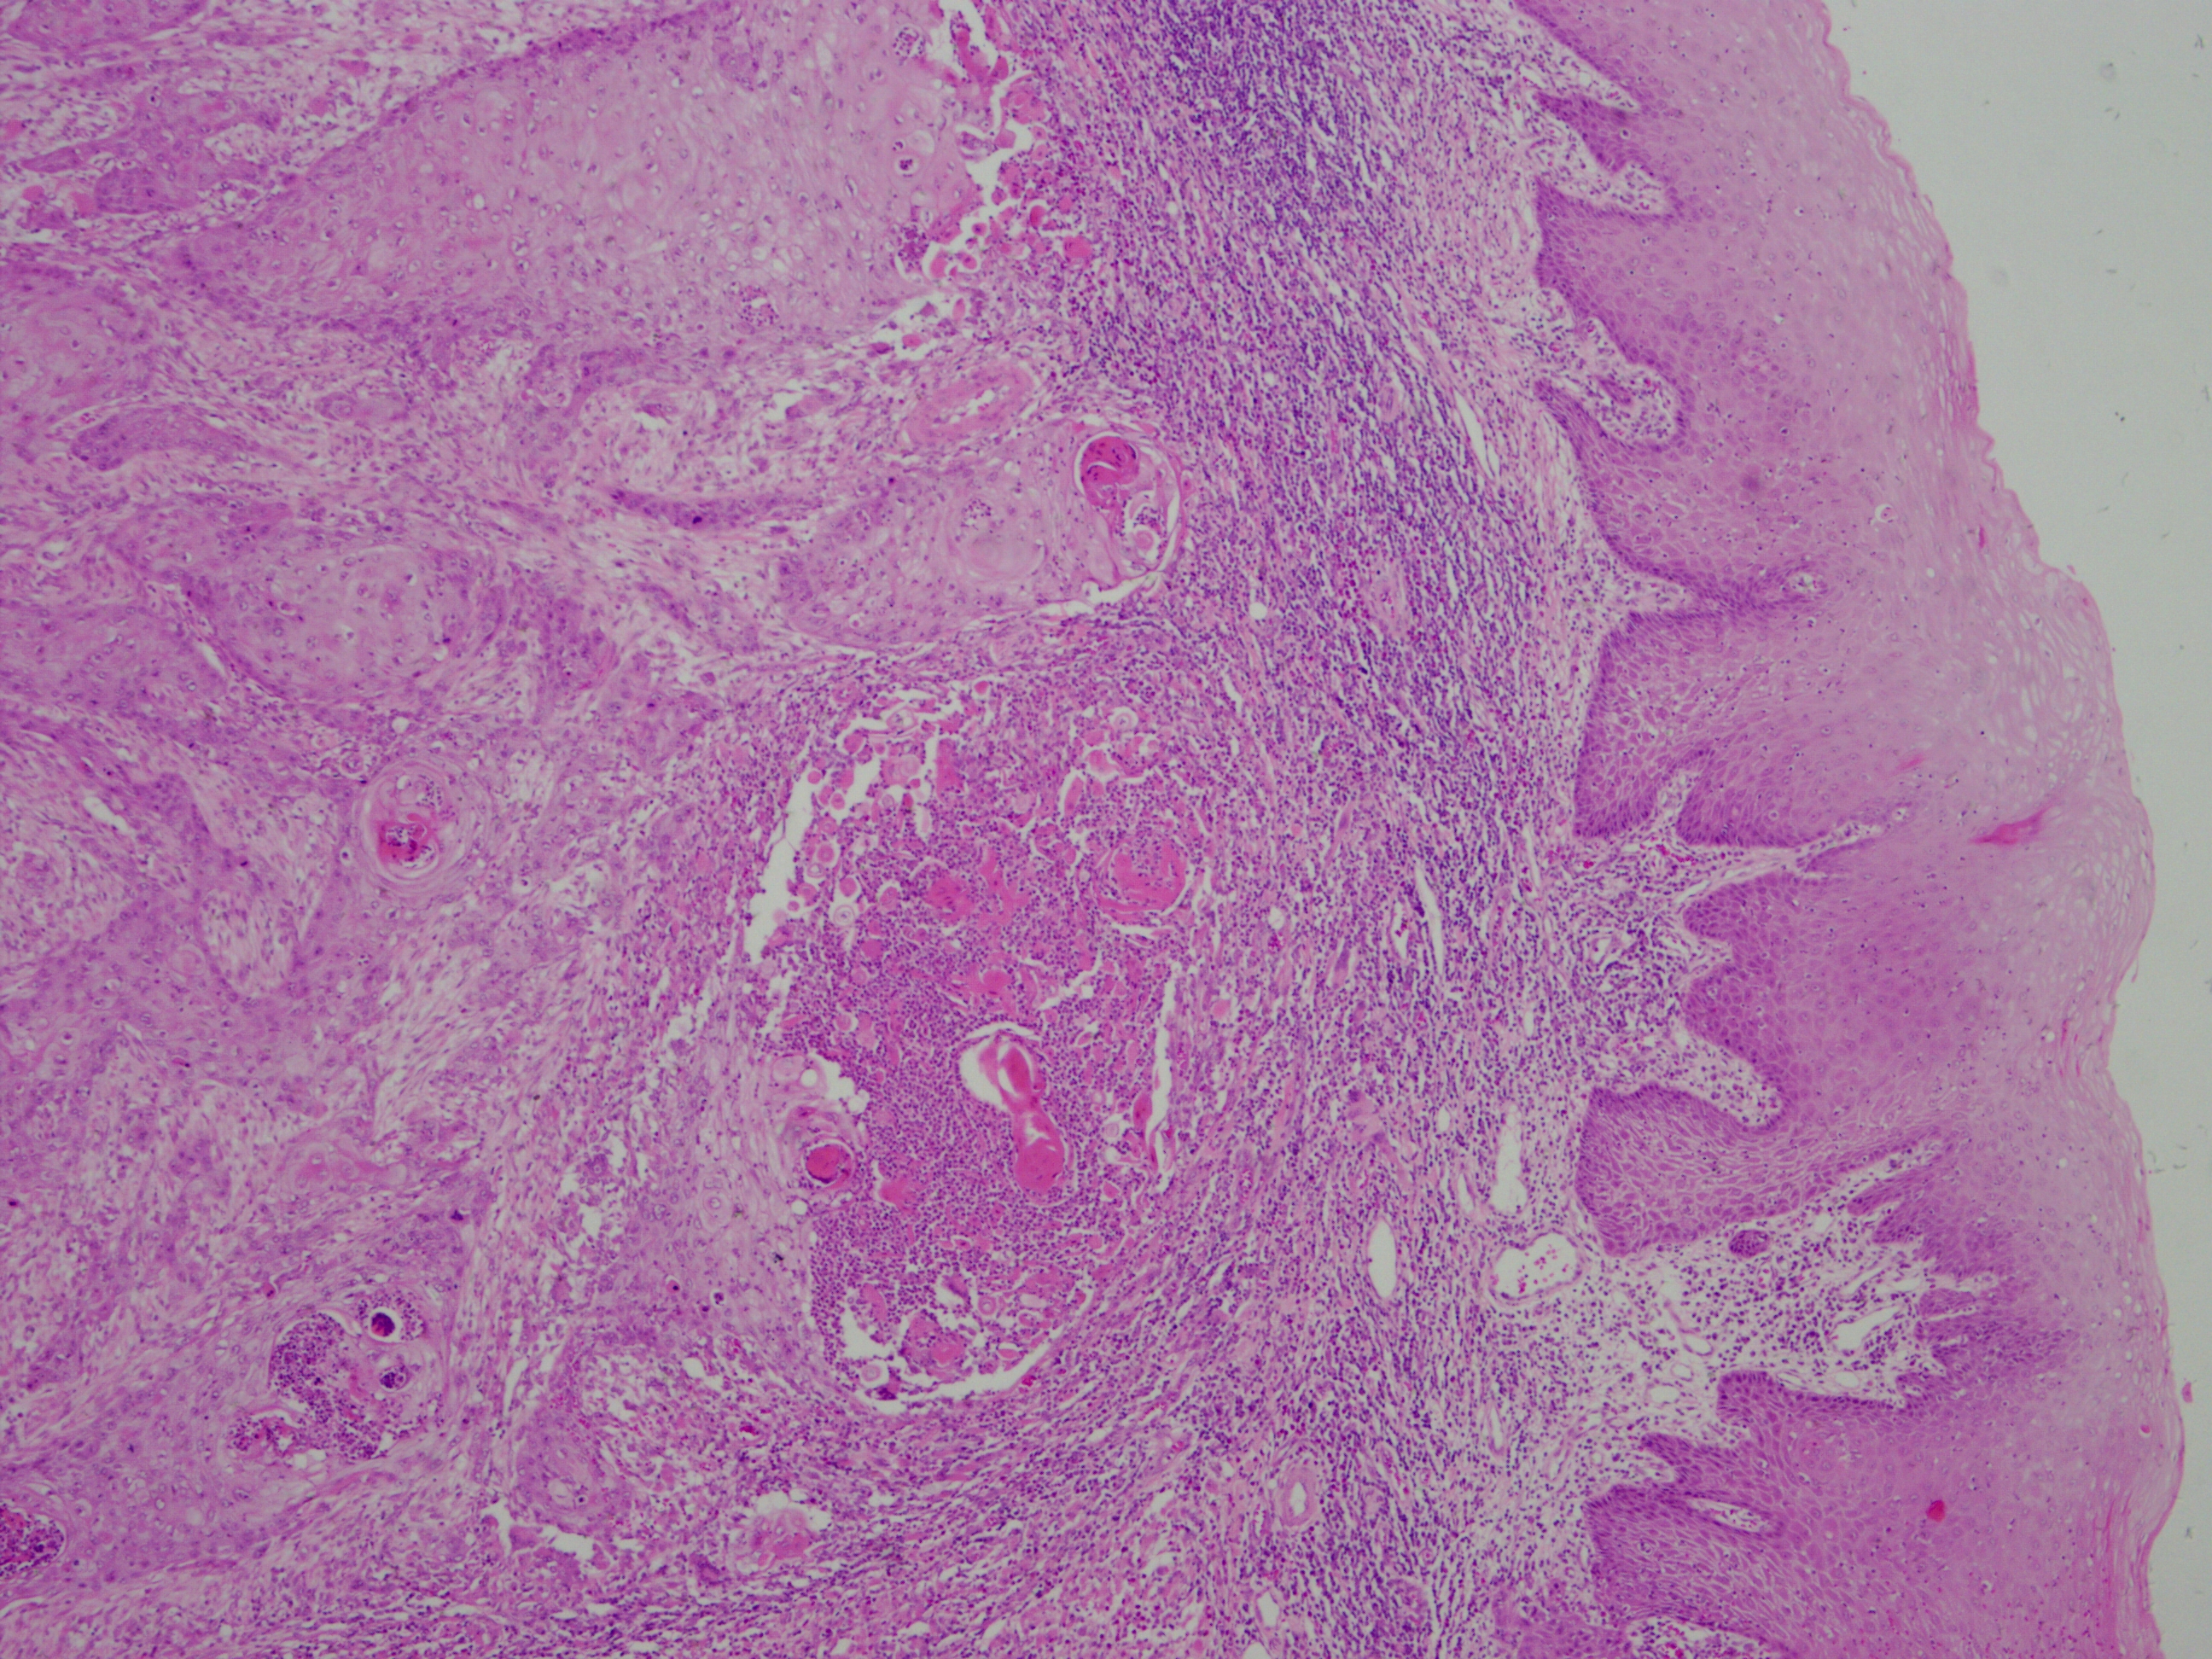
Image 1: H&E stain, original magnification x40.
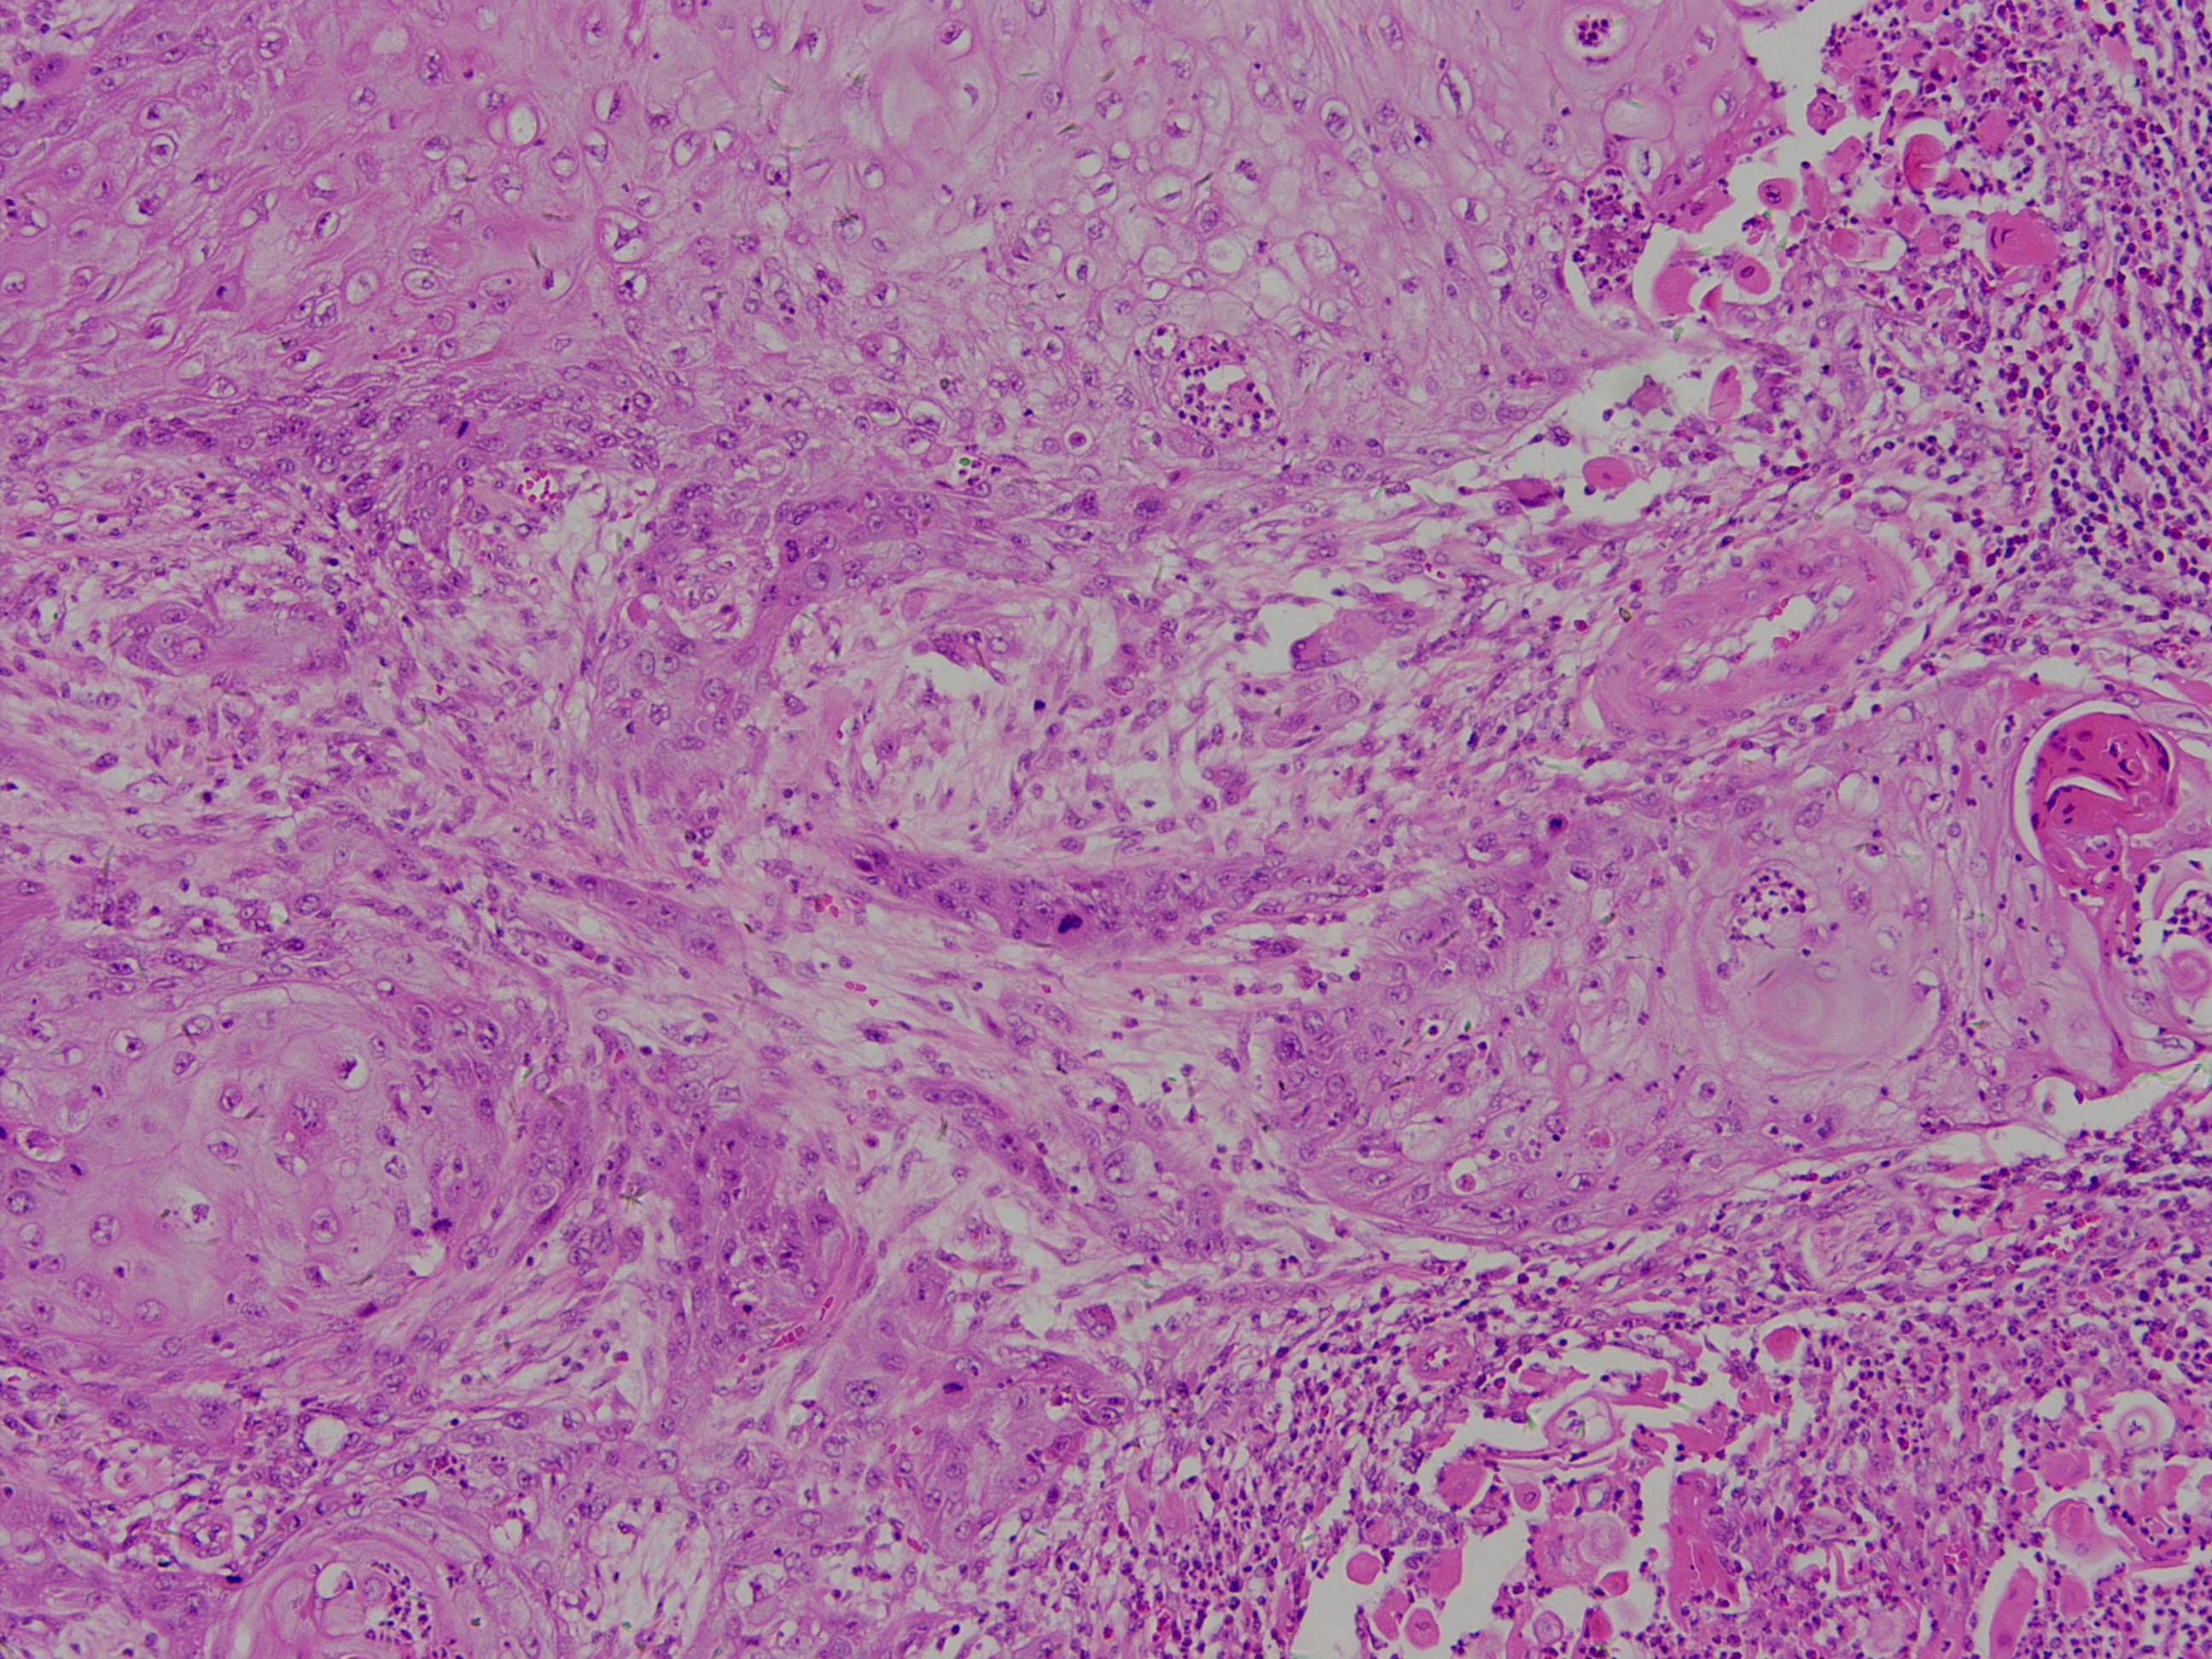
Image 2: H&E stain, original magnification x100.
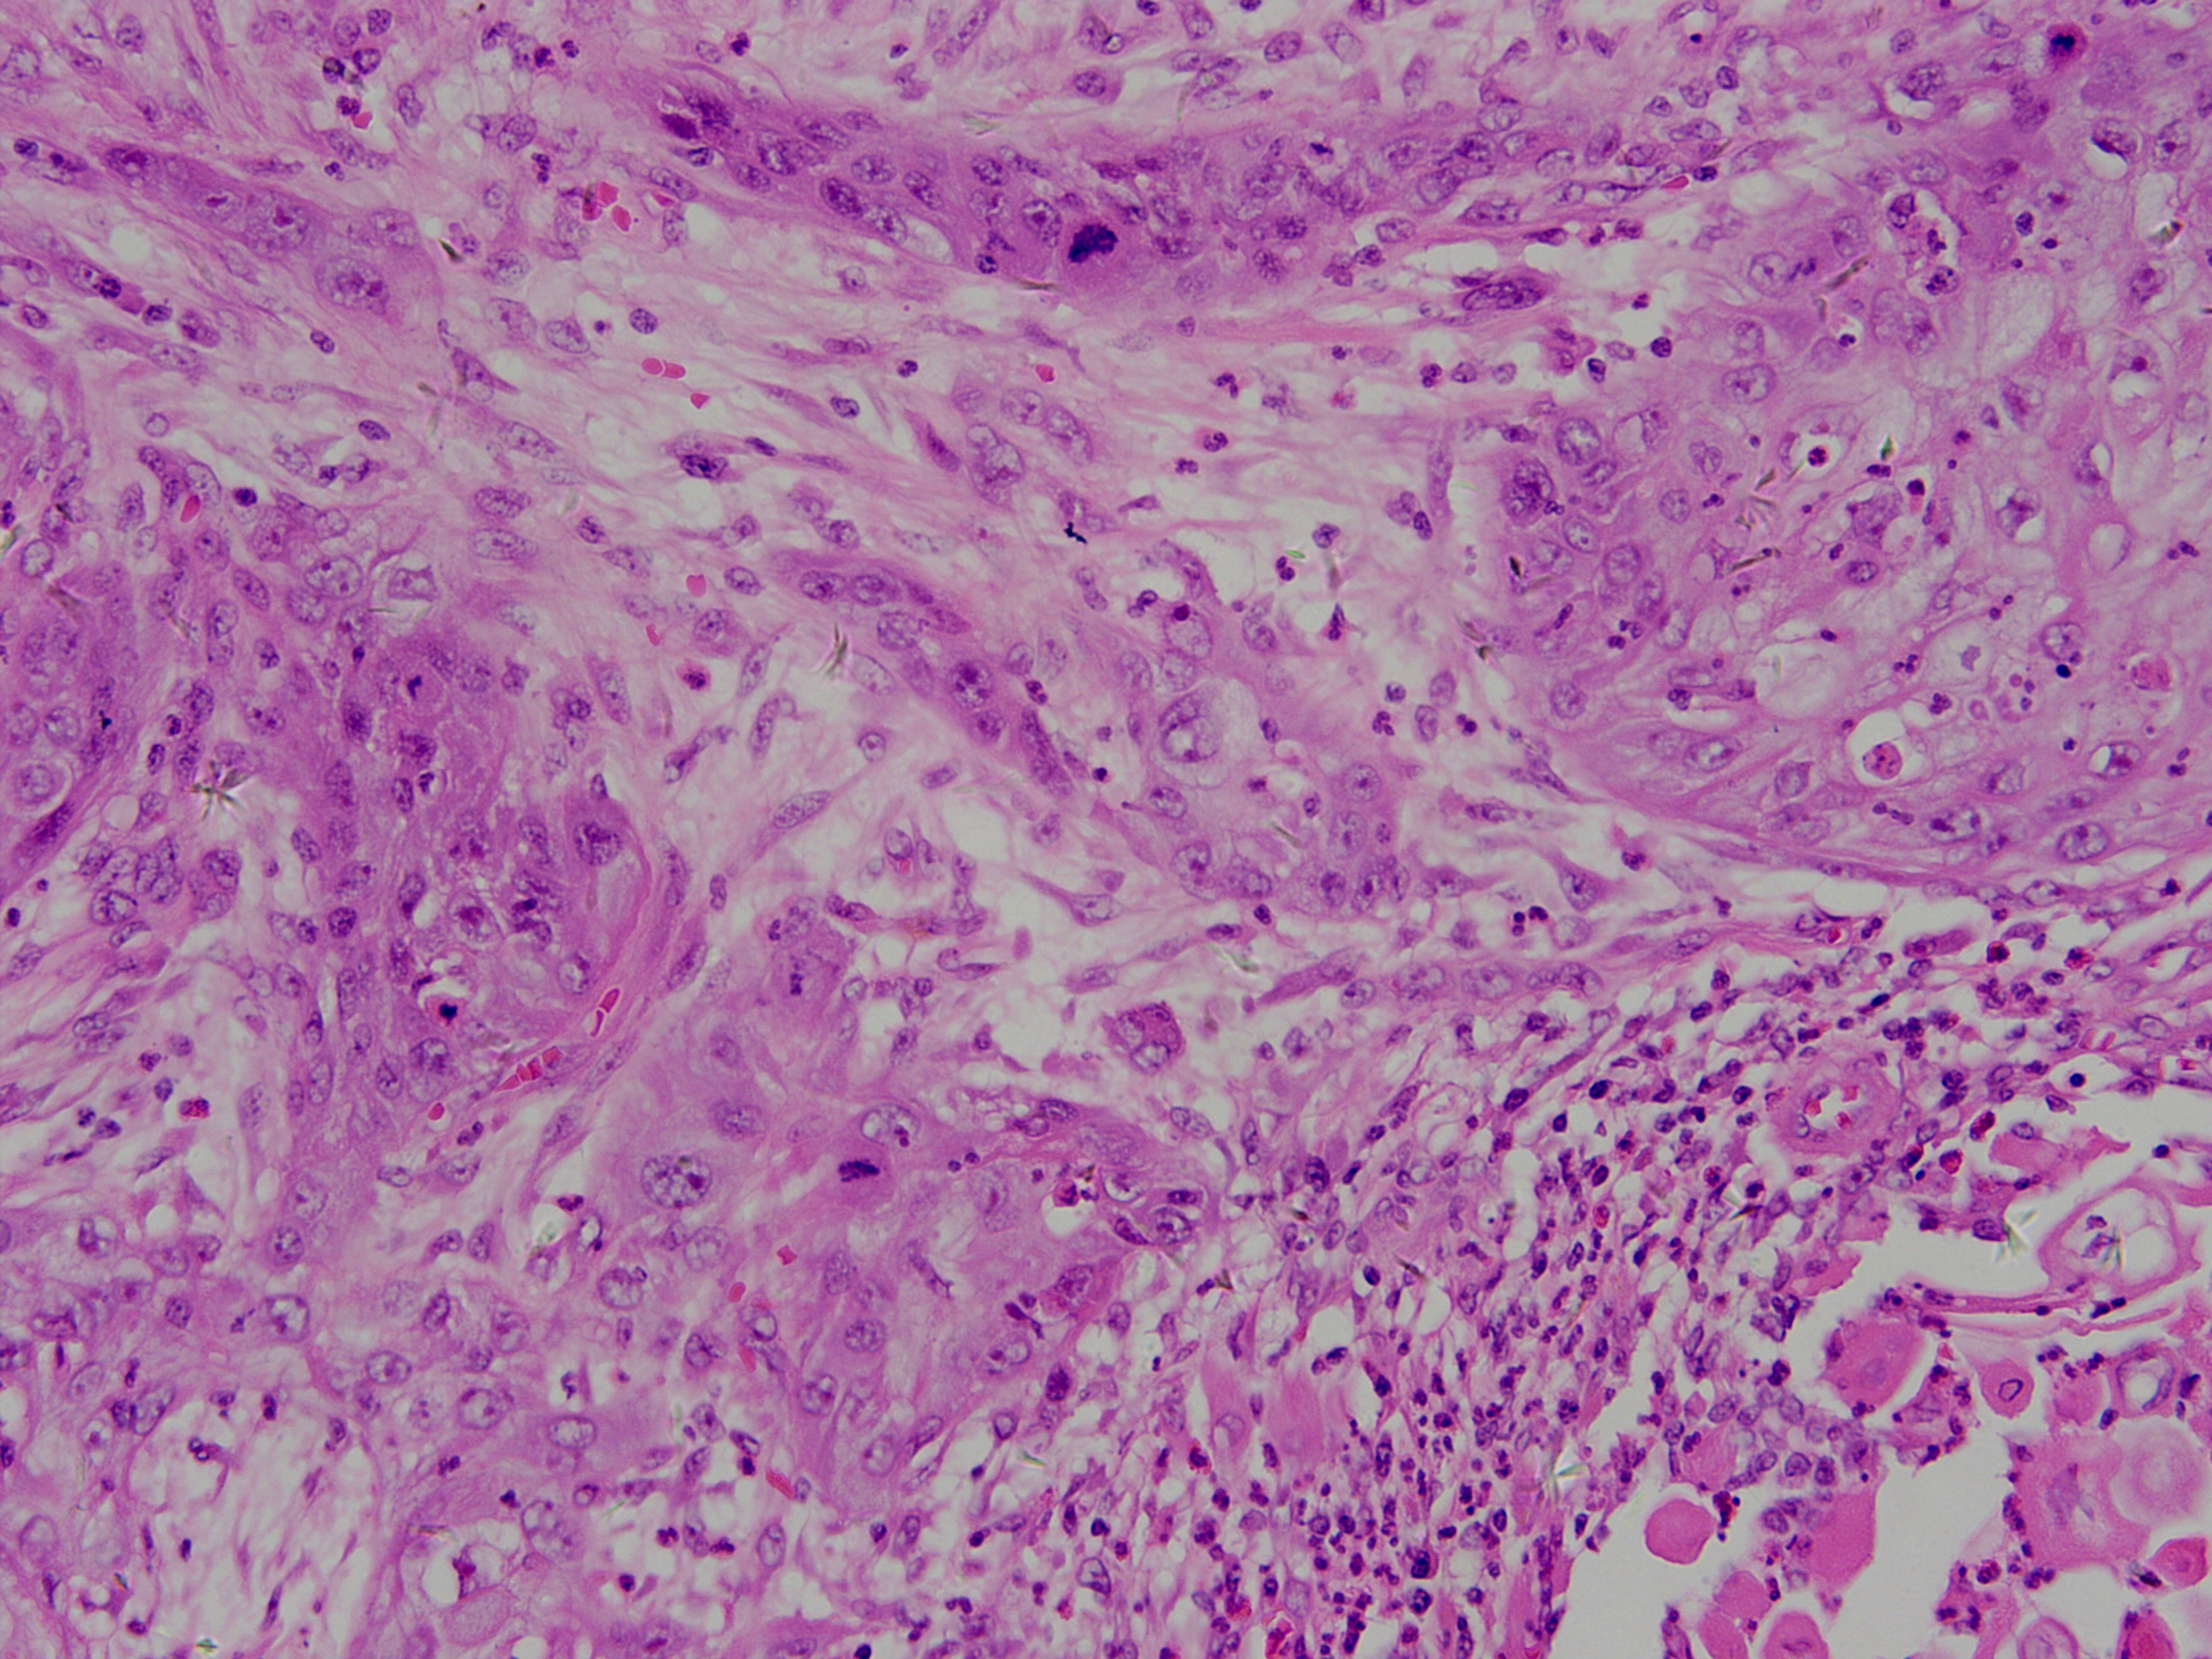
Image 3: H&E stain, original magnification x200.
Light microscopy, hematoxylin and eosin stain, tissue from the tongue. In view is the tumor.
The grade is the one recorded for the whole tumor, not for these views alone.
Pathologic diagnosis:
Squamous cell carcinoma, well differentiated.